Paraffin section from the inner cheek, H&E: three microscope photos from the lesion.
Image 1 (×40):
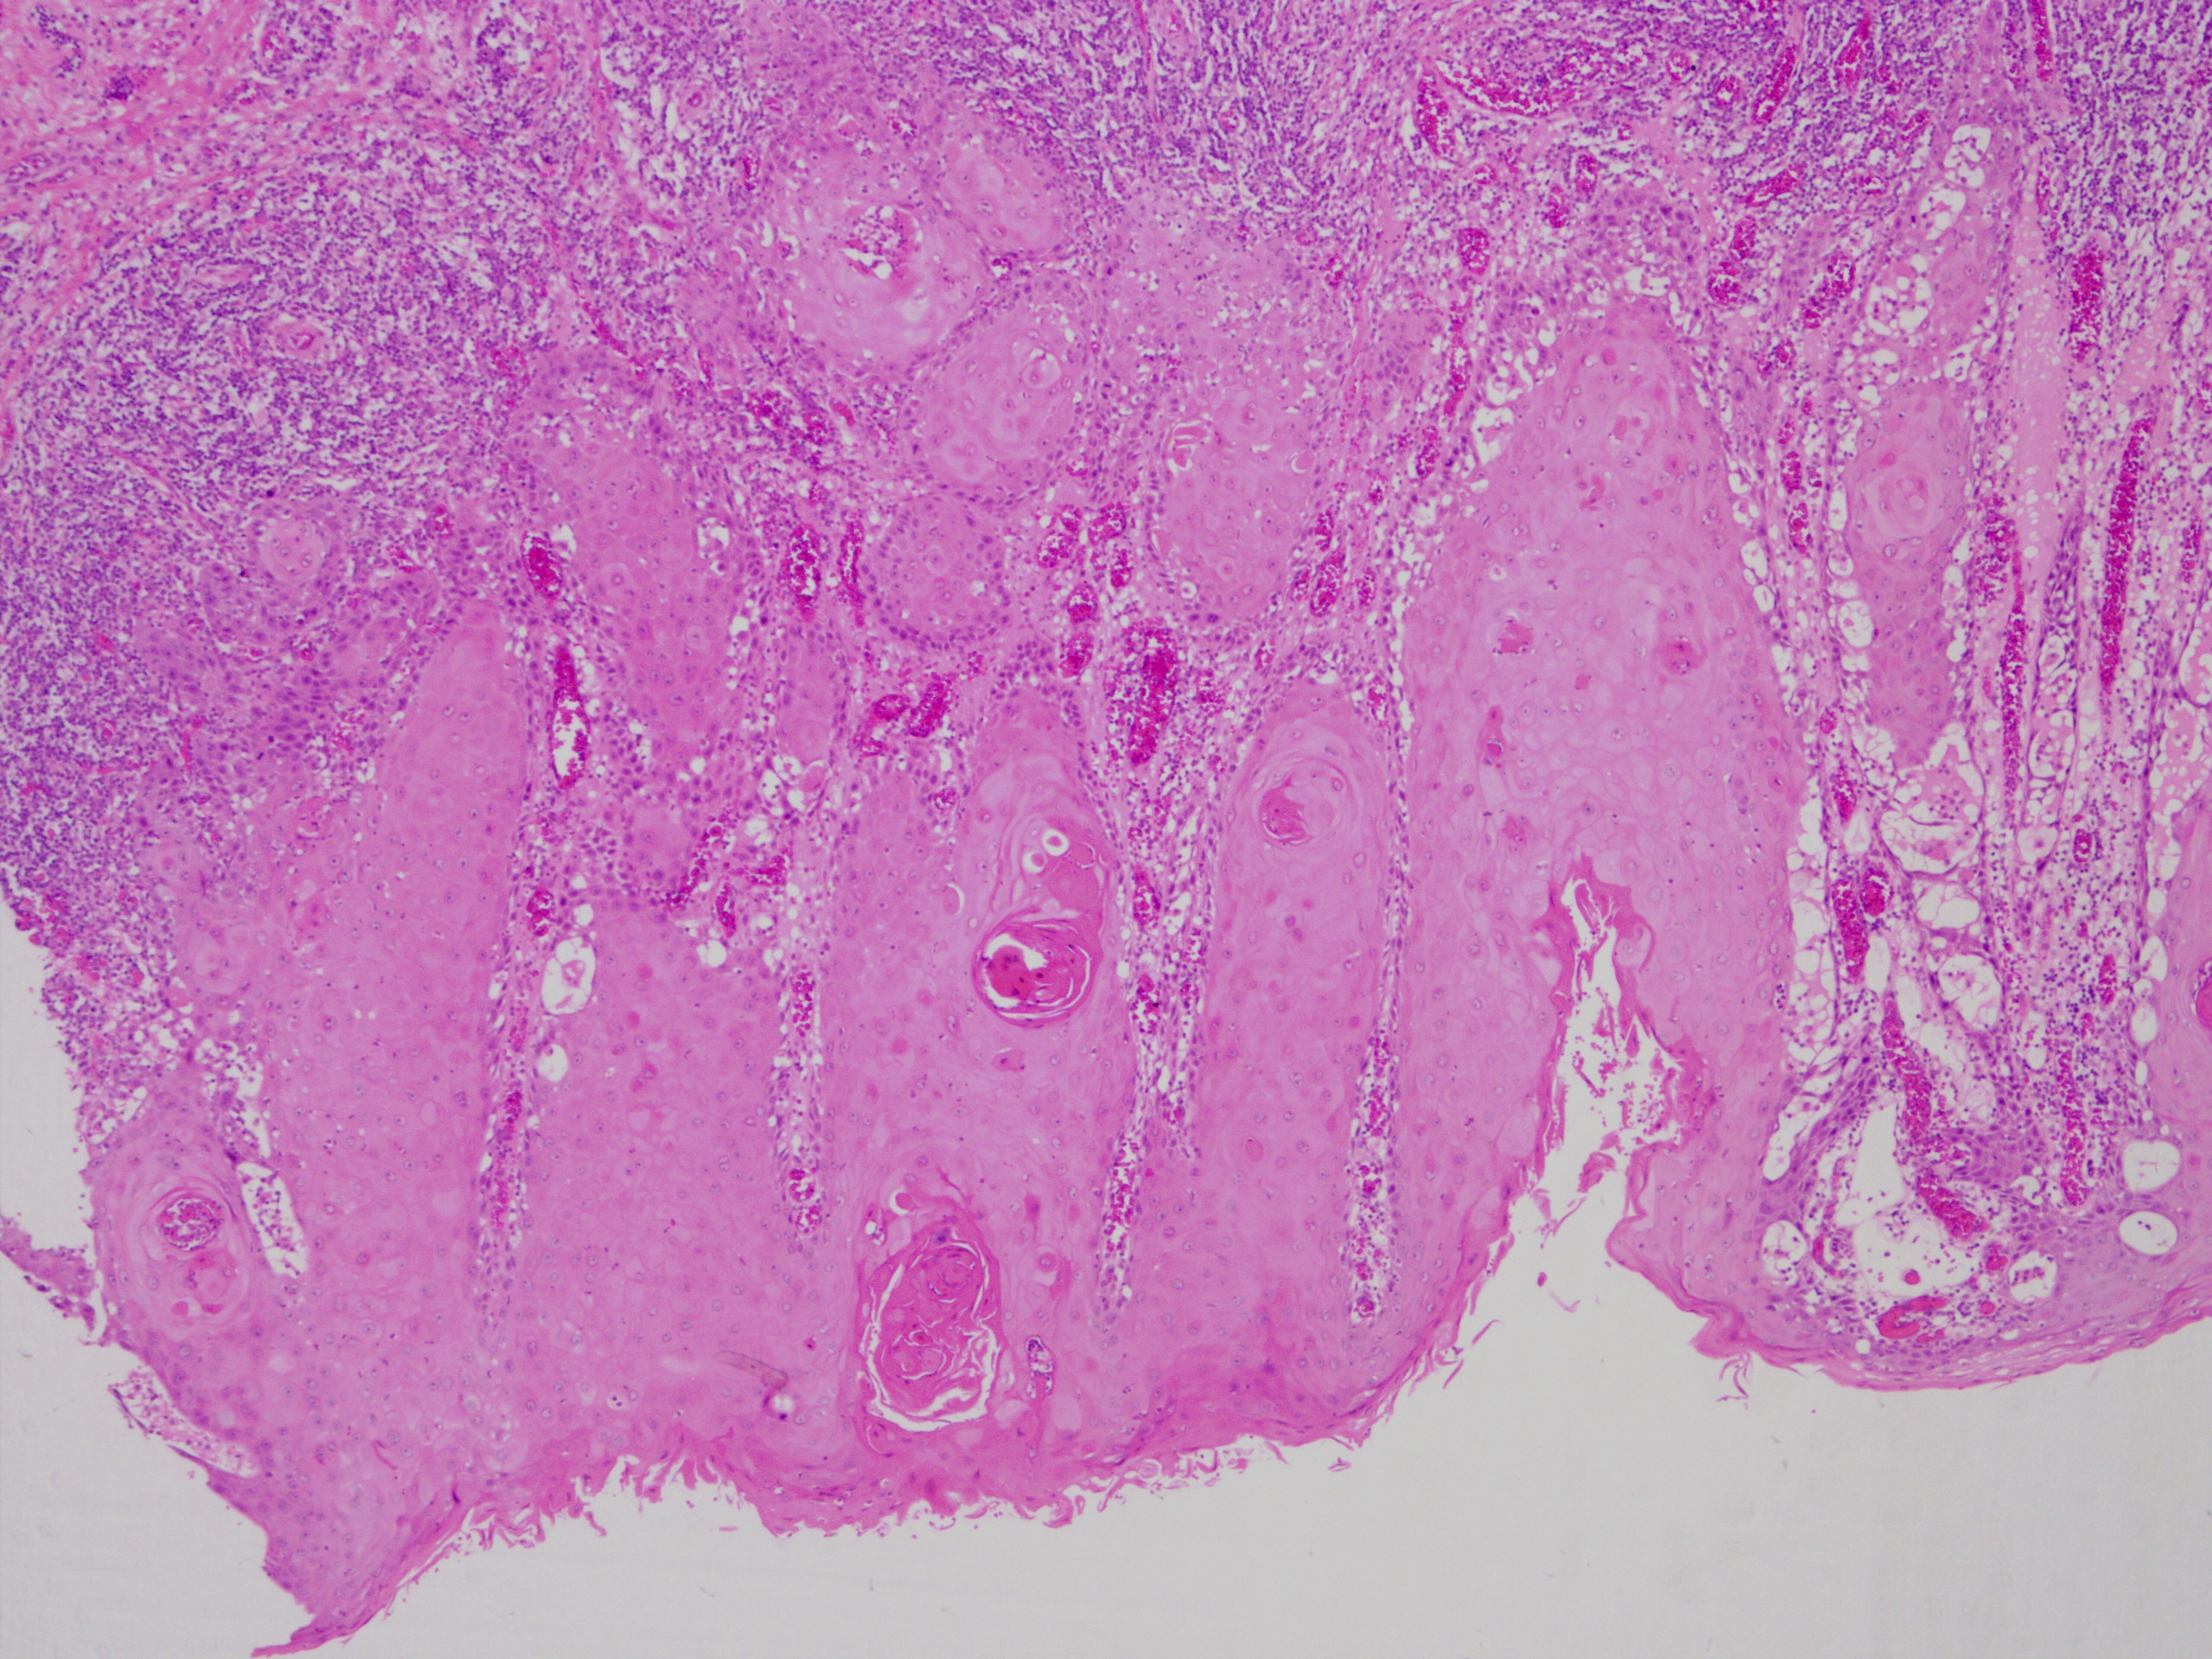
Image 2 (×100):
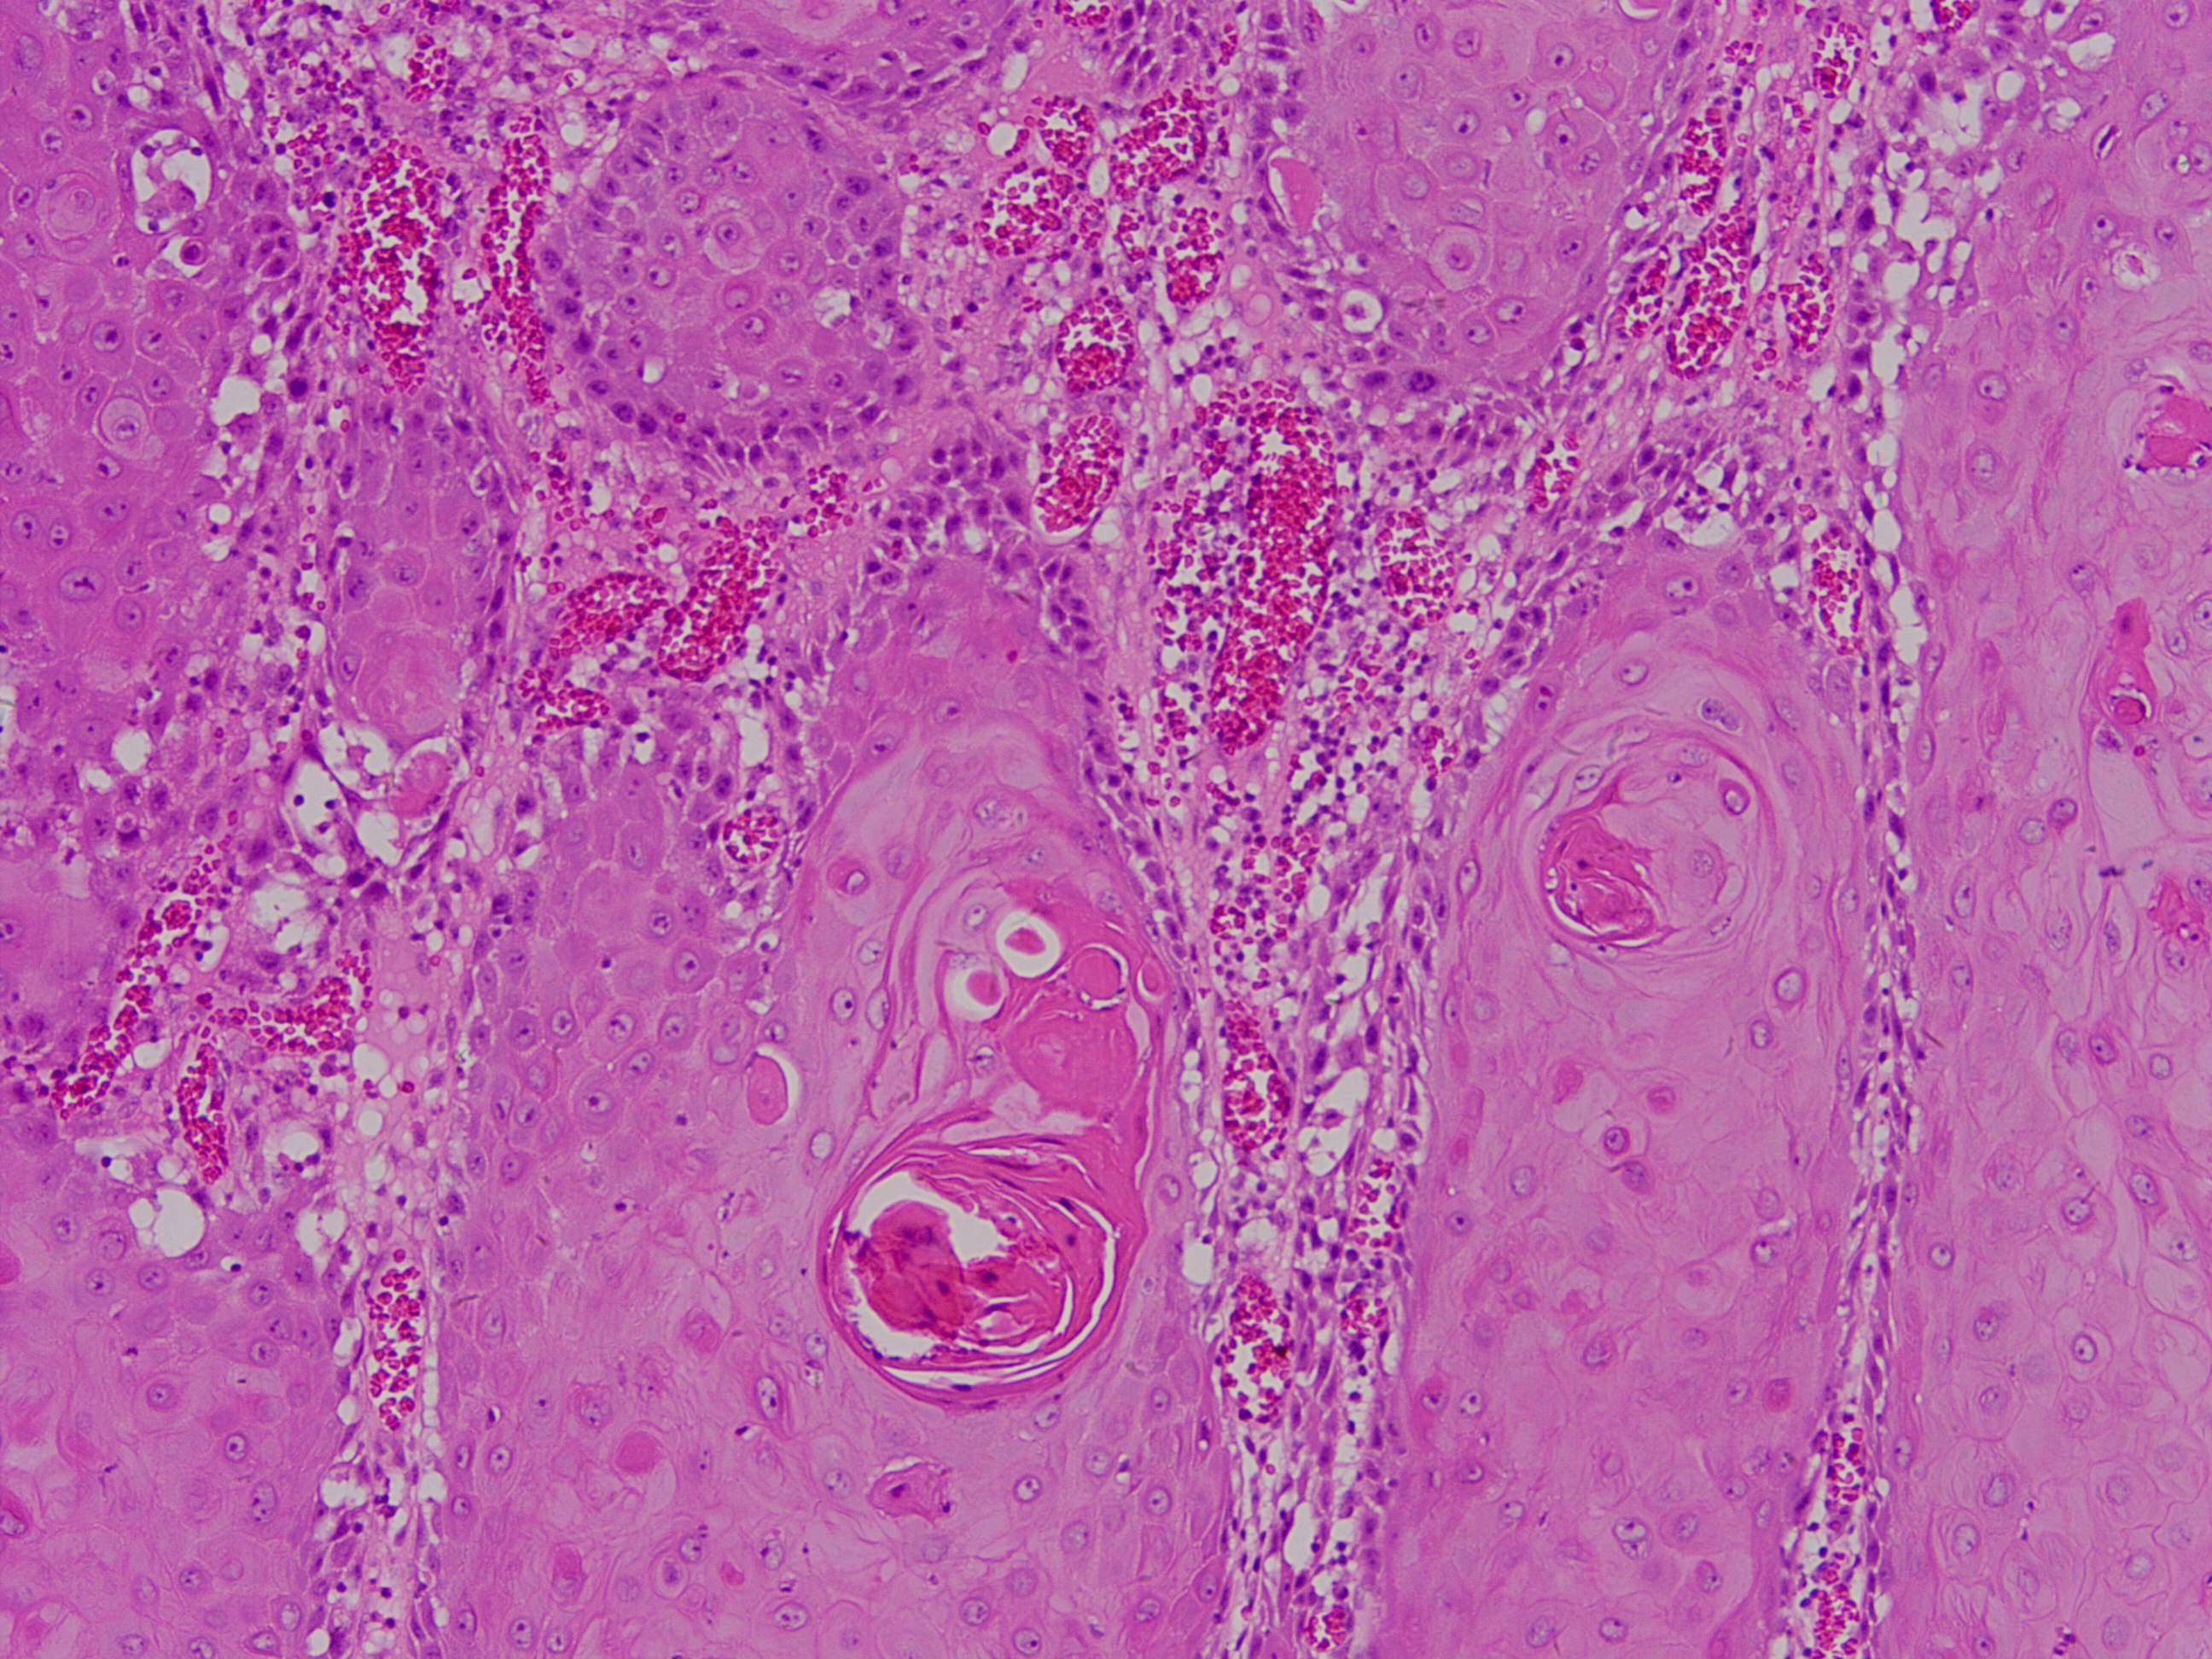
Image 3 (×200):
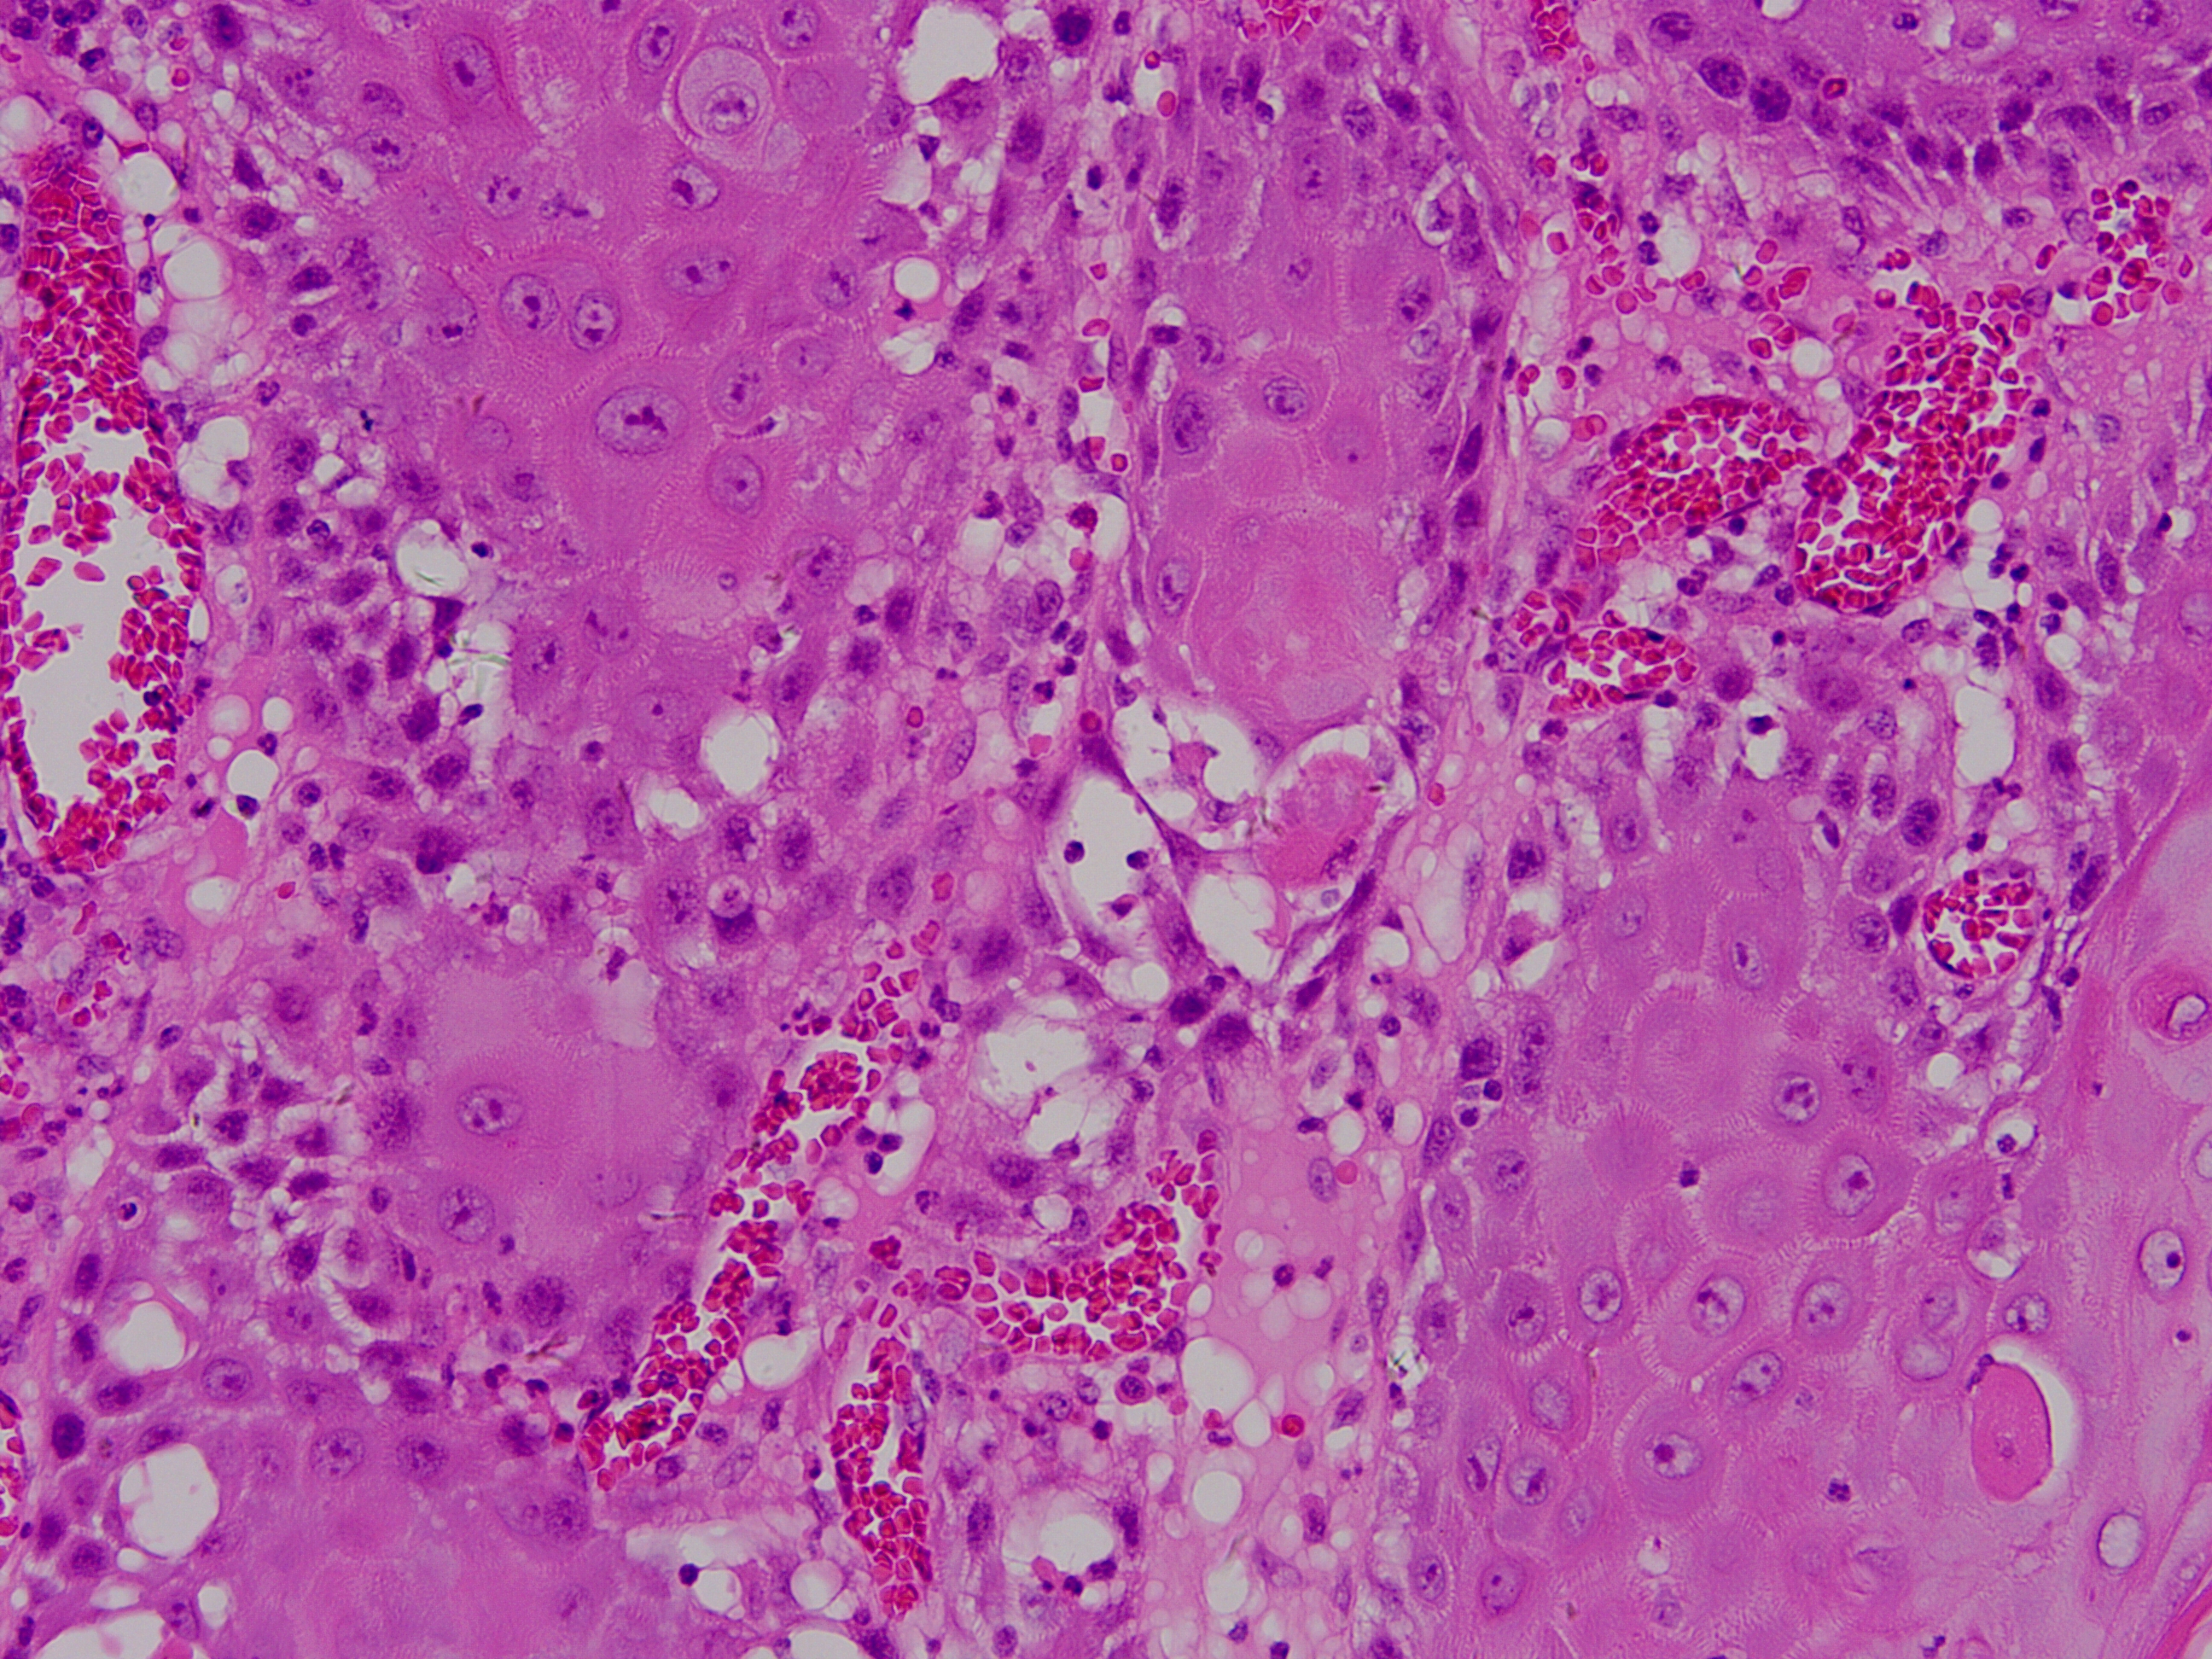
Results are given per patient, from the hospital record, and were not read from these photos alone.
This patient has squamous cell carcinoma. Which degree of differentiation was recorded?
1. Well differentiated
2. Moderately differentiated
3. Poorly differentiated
Well differentiated (option 1).
The record shows no perineural invasion (PNI), vascular invasion or regional lymph node metastasis. The record gives the surgical margin as negative.